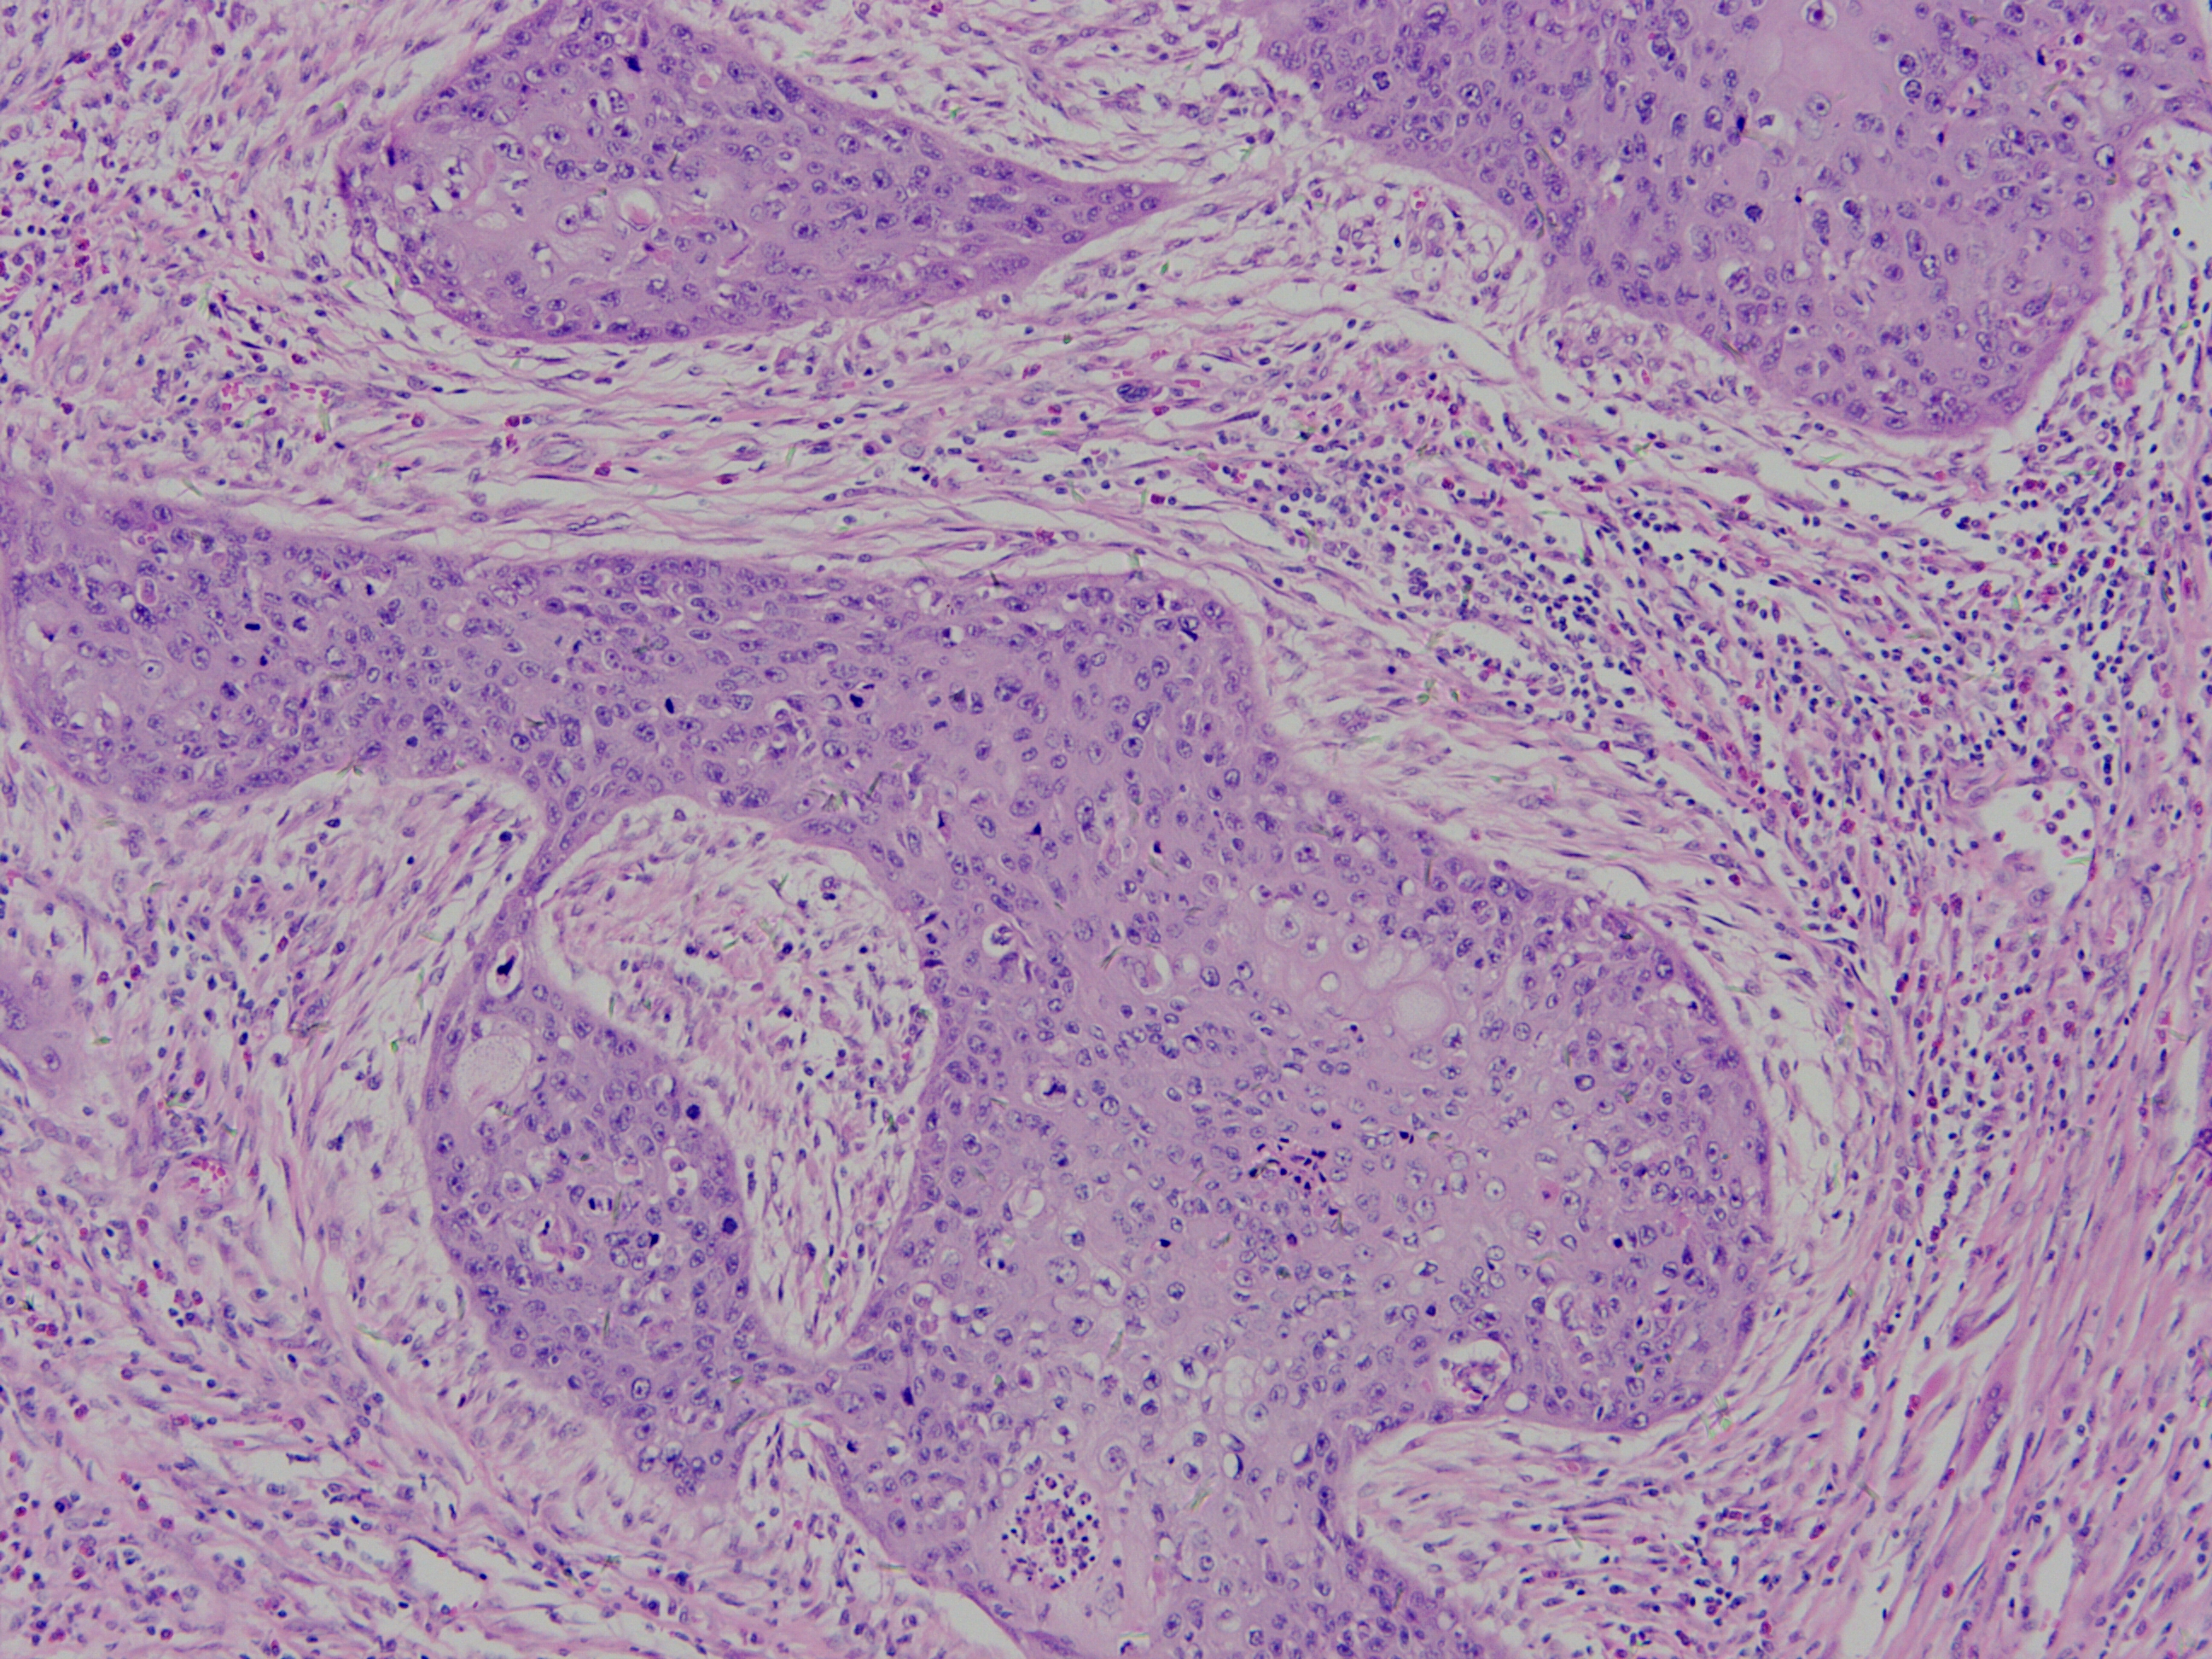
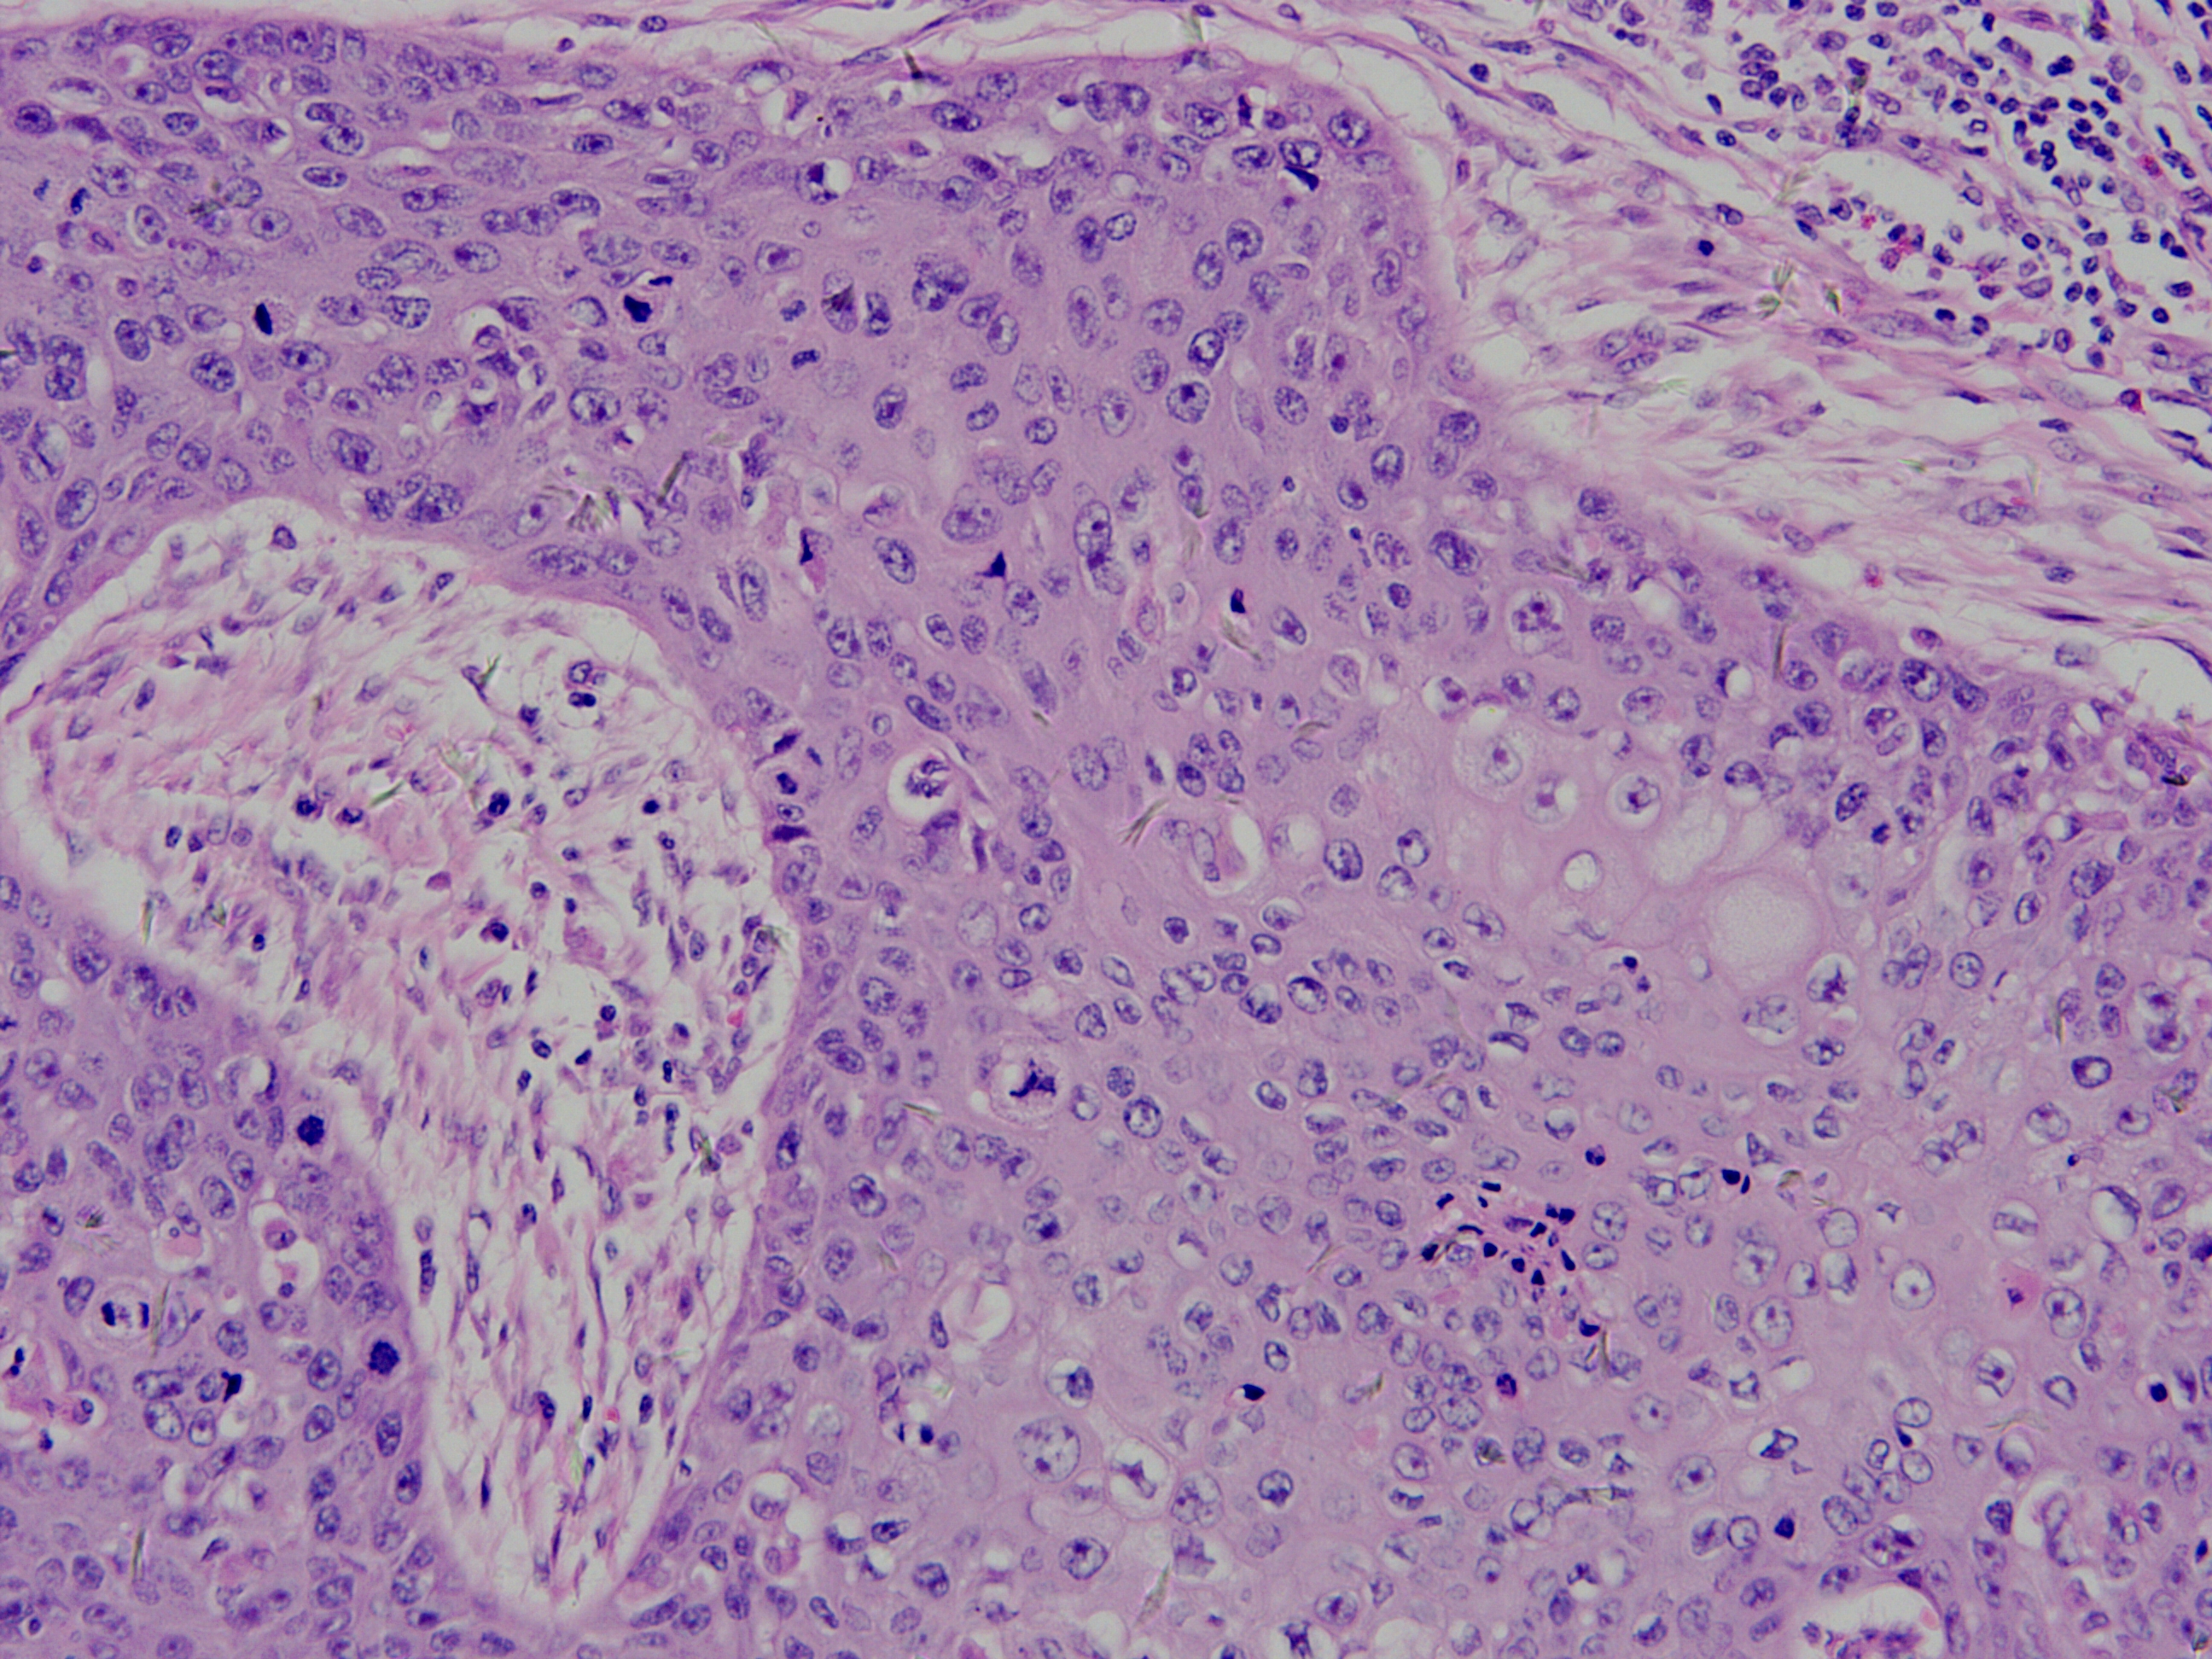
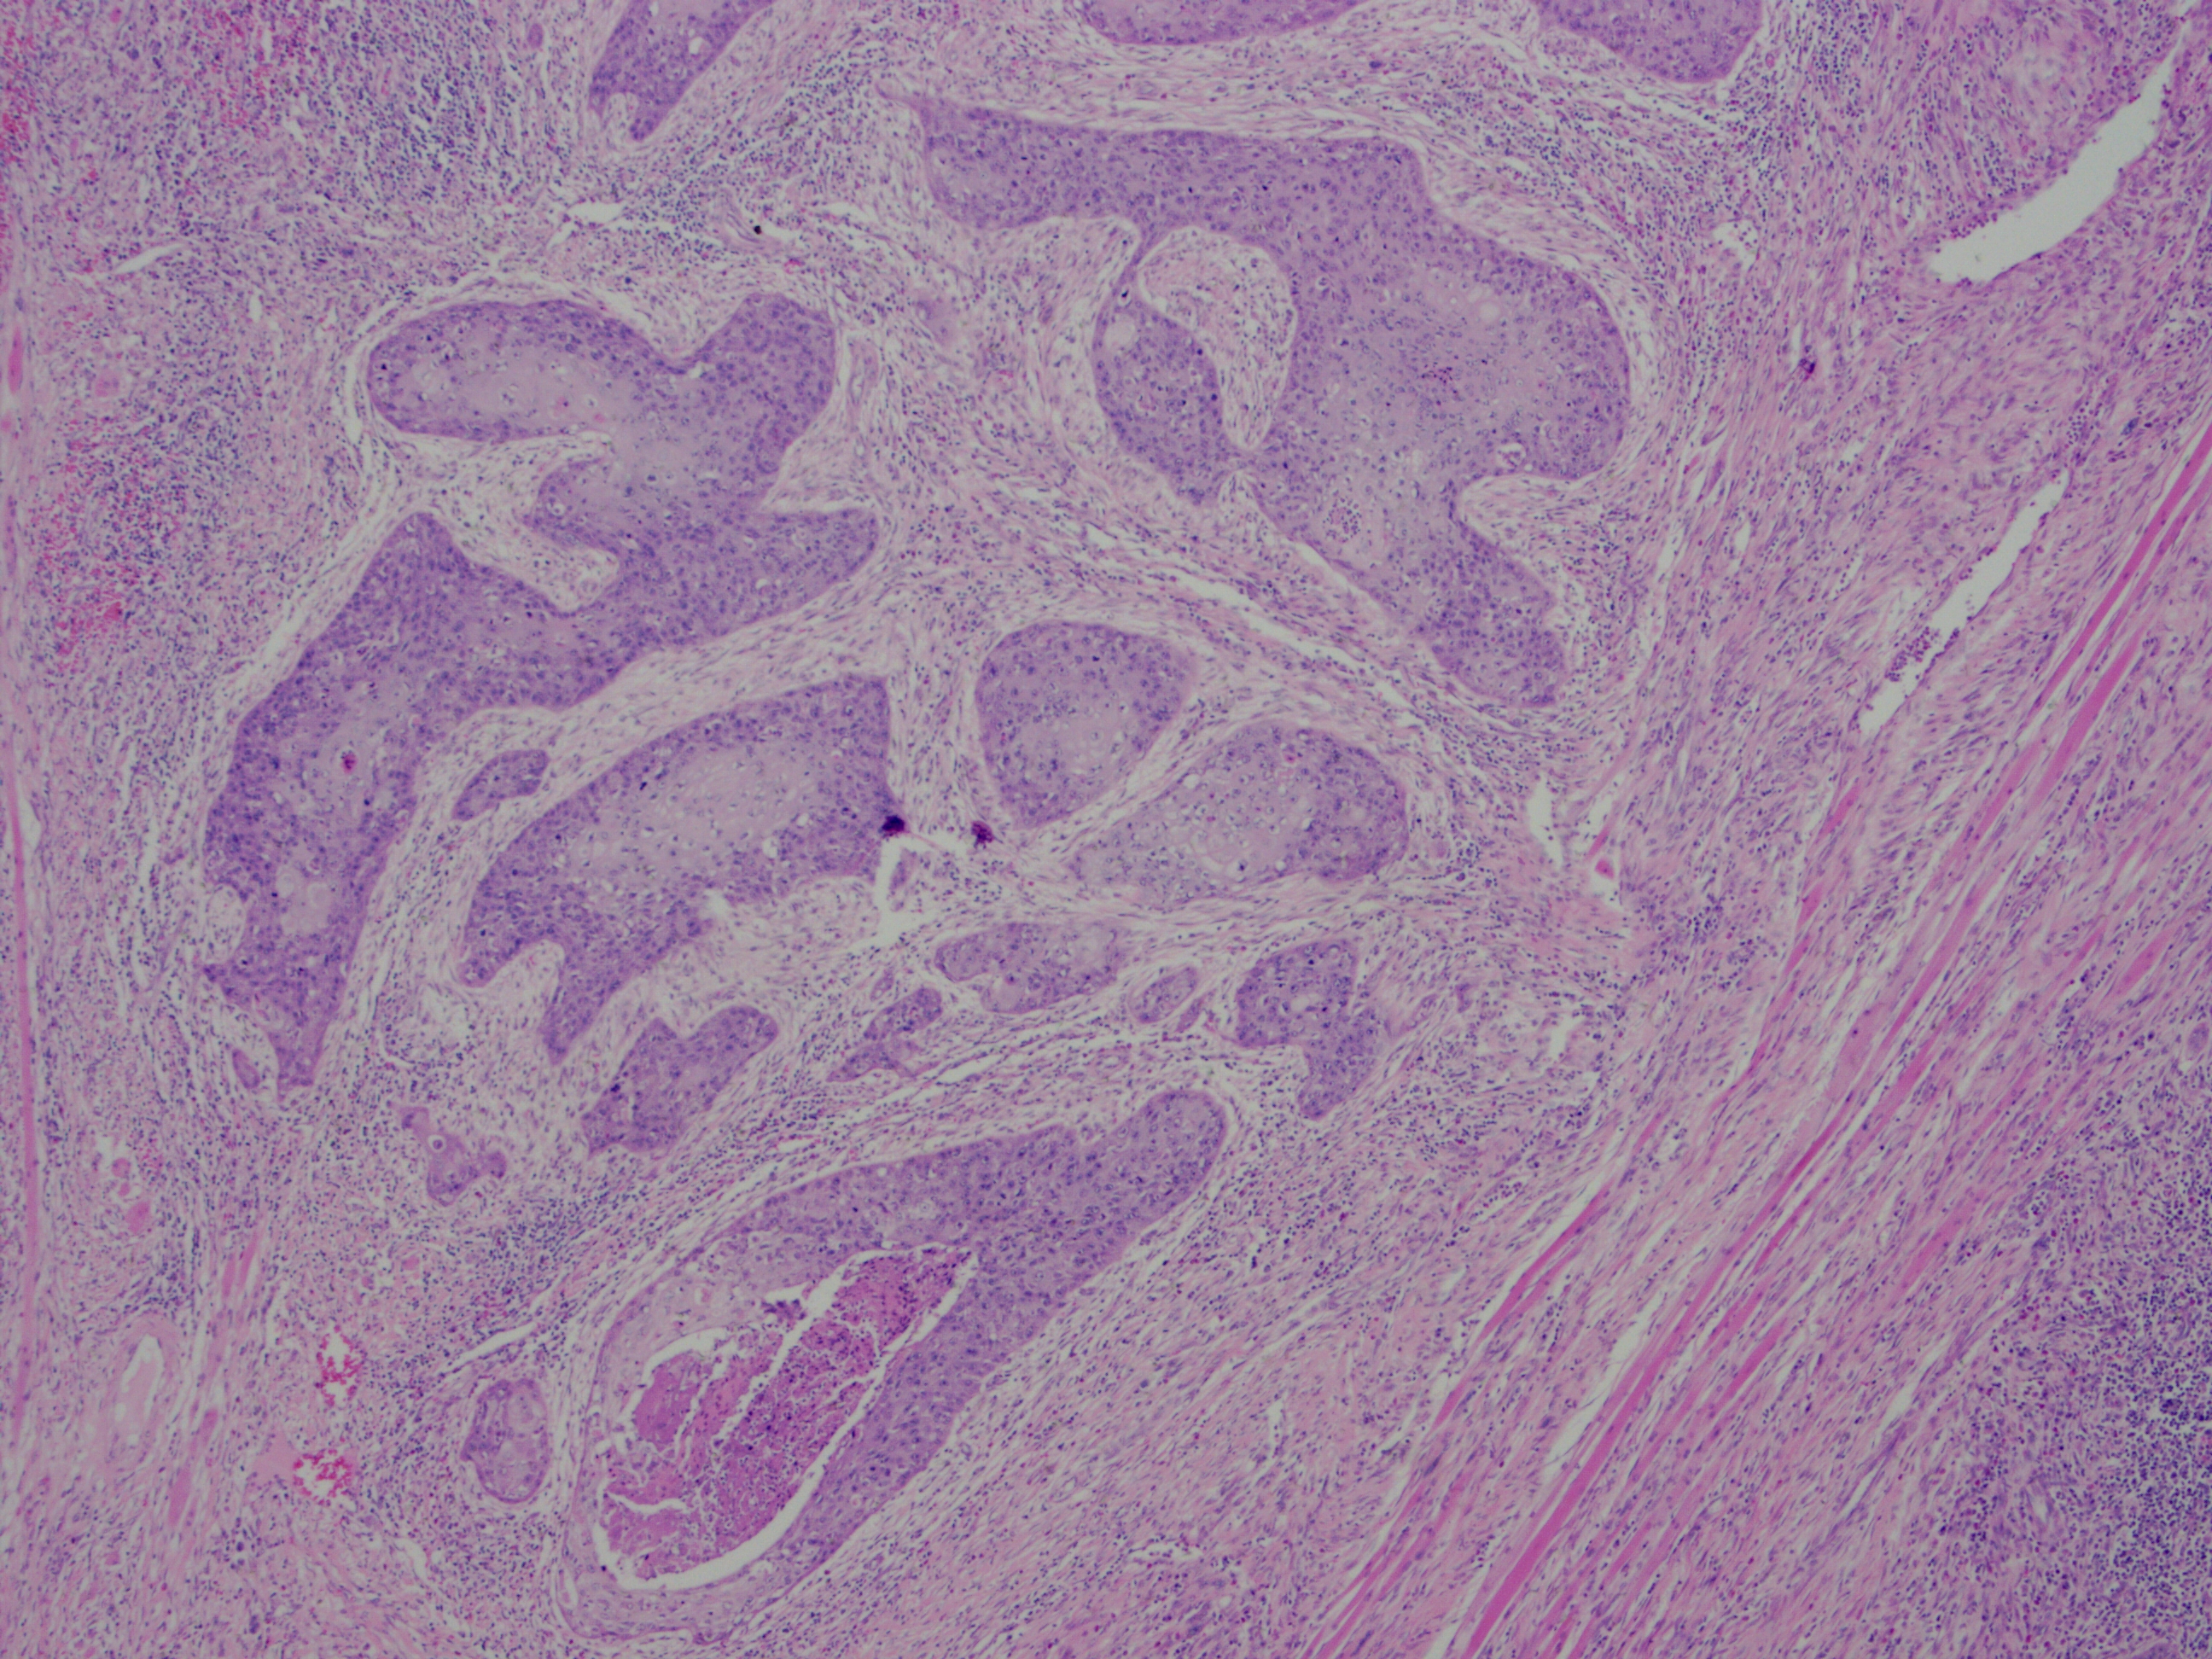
H&E-stained tissue from a patient who had surgery for a lesion of the gingiva or jaw. The photos show the tumor core using 10x, 20x and 4x objectives, in that order.
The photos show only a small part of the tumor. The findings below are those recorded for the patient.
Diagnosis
Squamous cell carcinoma (SCC), moderately differentiated.
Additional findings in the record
The record also documents metastasis to head and neck lymph nodes. The record does not list perineural invasion or intravascular tumor emboli. The record gives the surgical margin as negative.